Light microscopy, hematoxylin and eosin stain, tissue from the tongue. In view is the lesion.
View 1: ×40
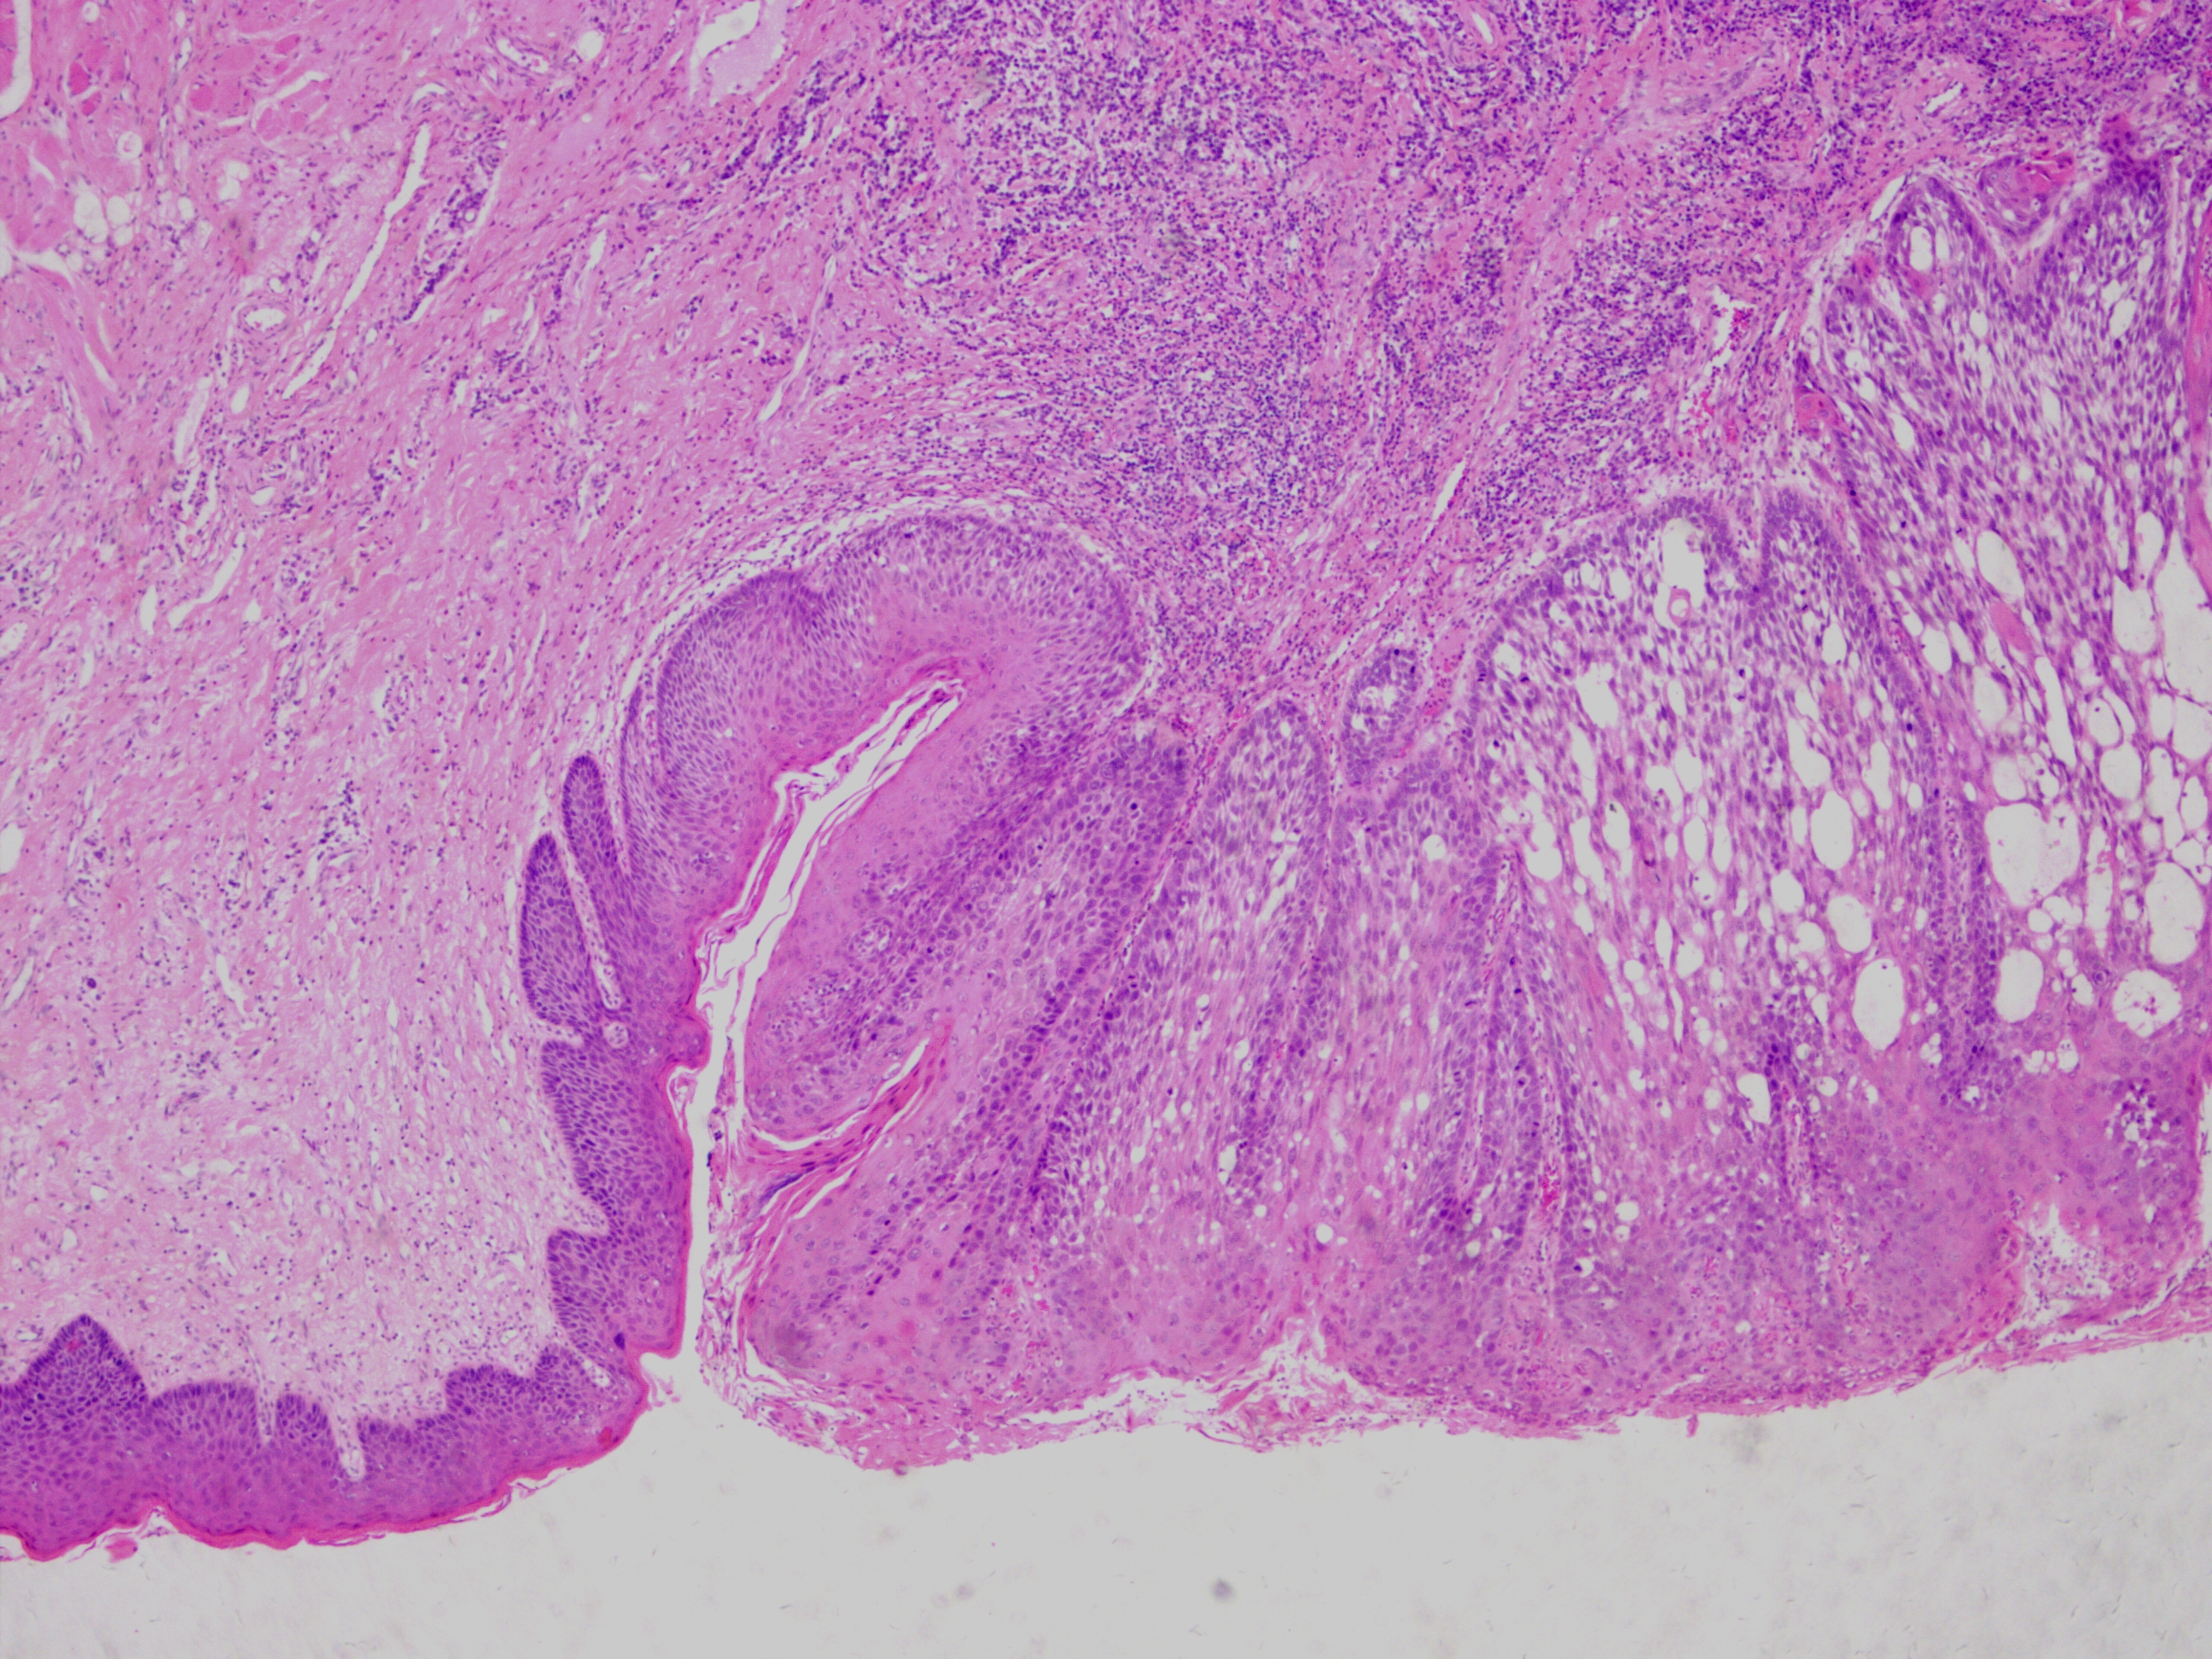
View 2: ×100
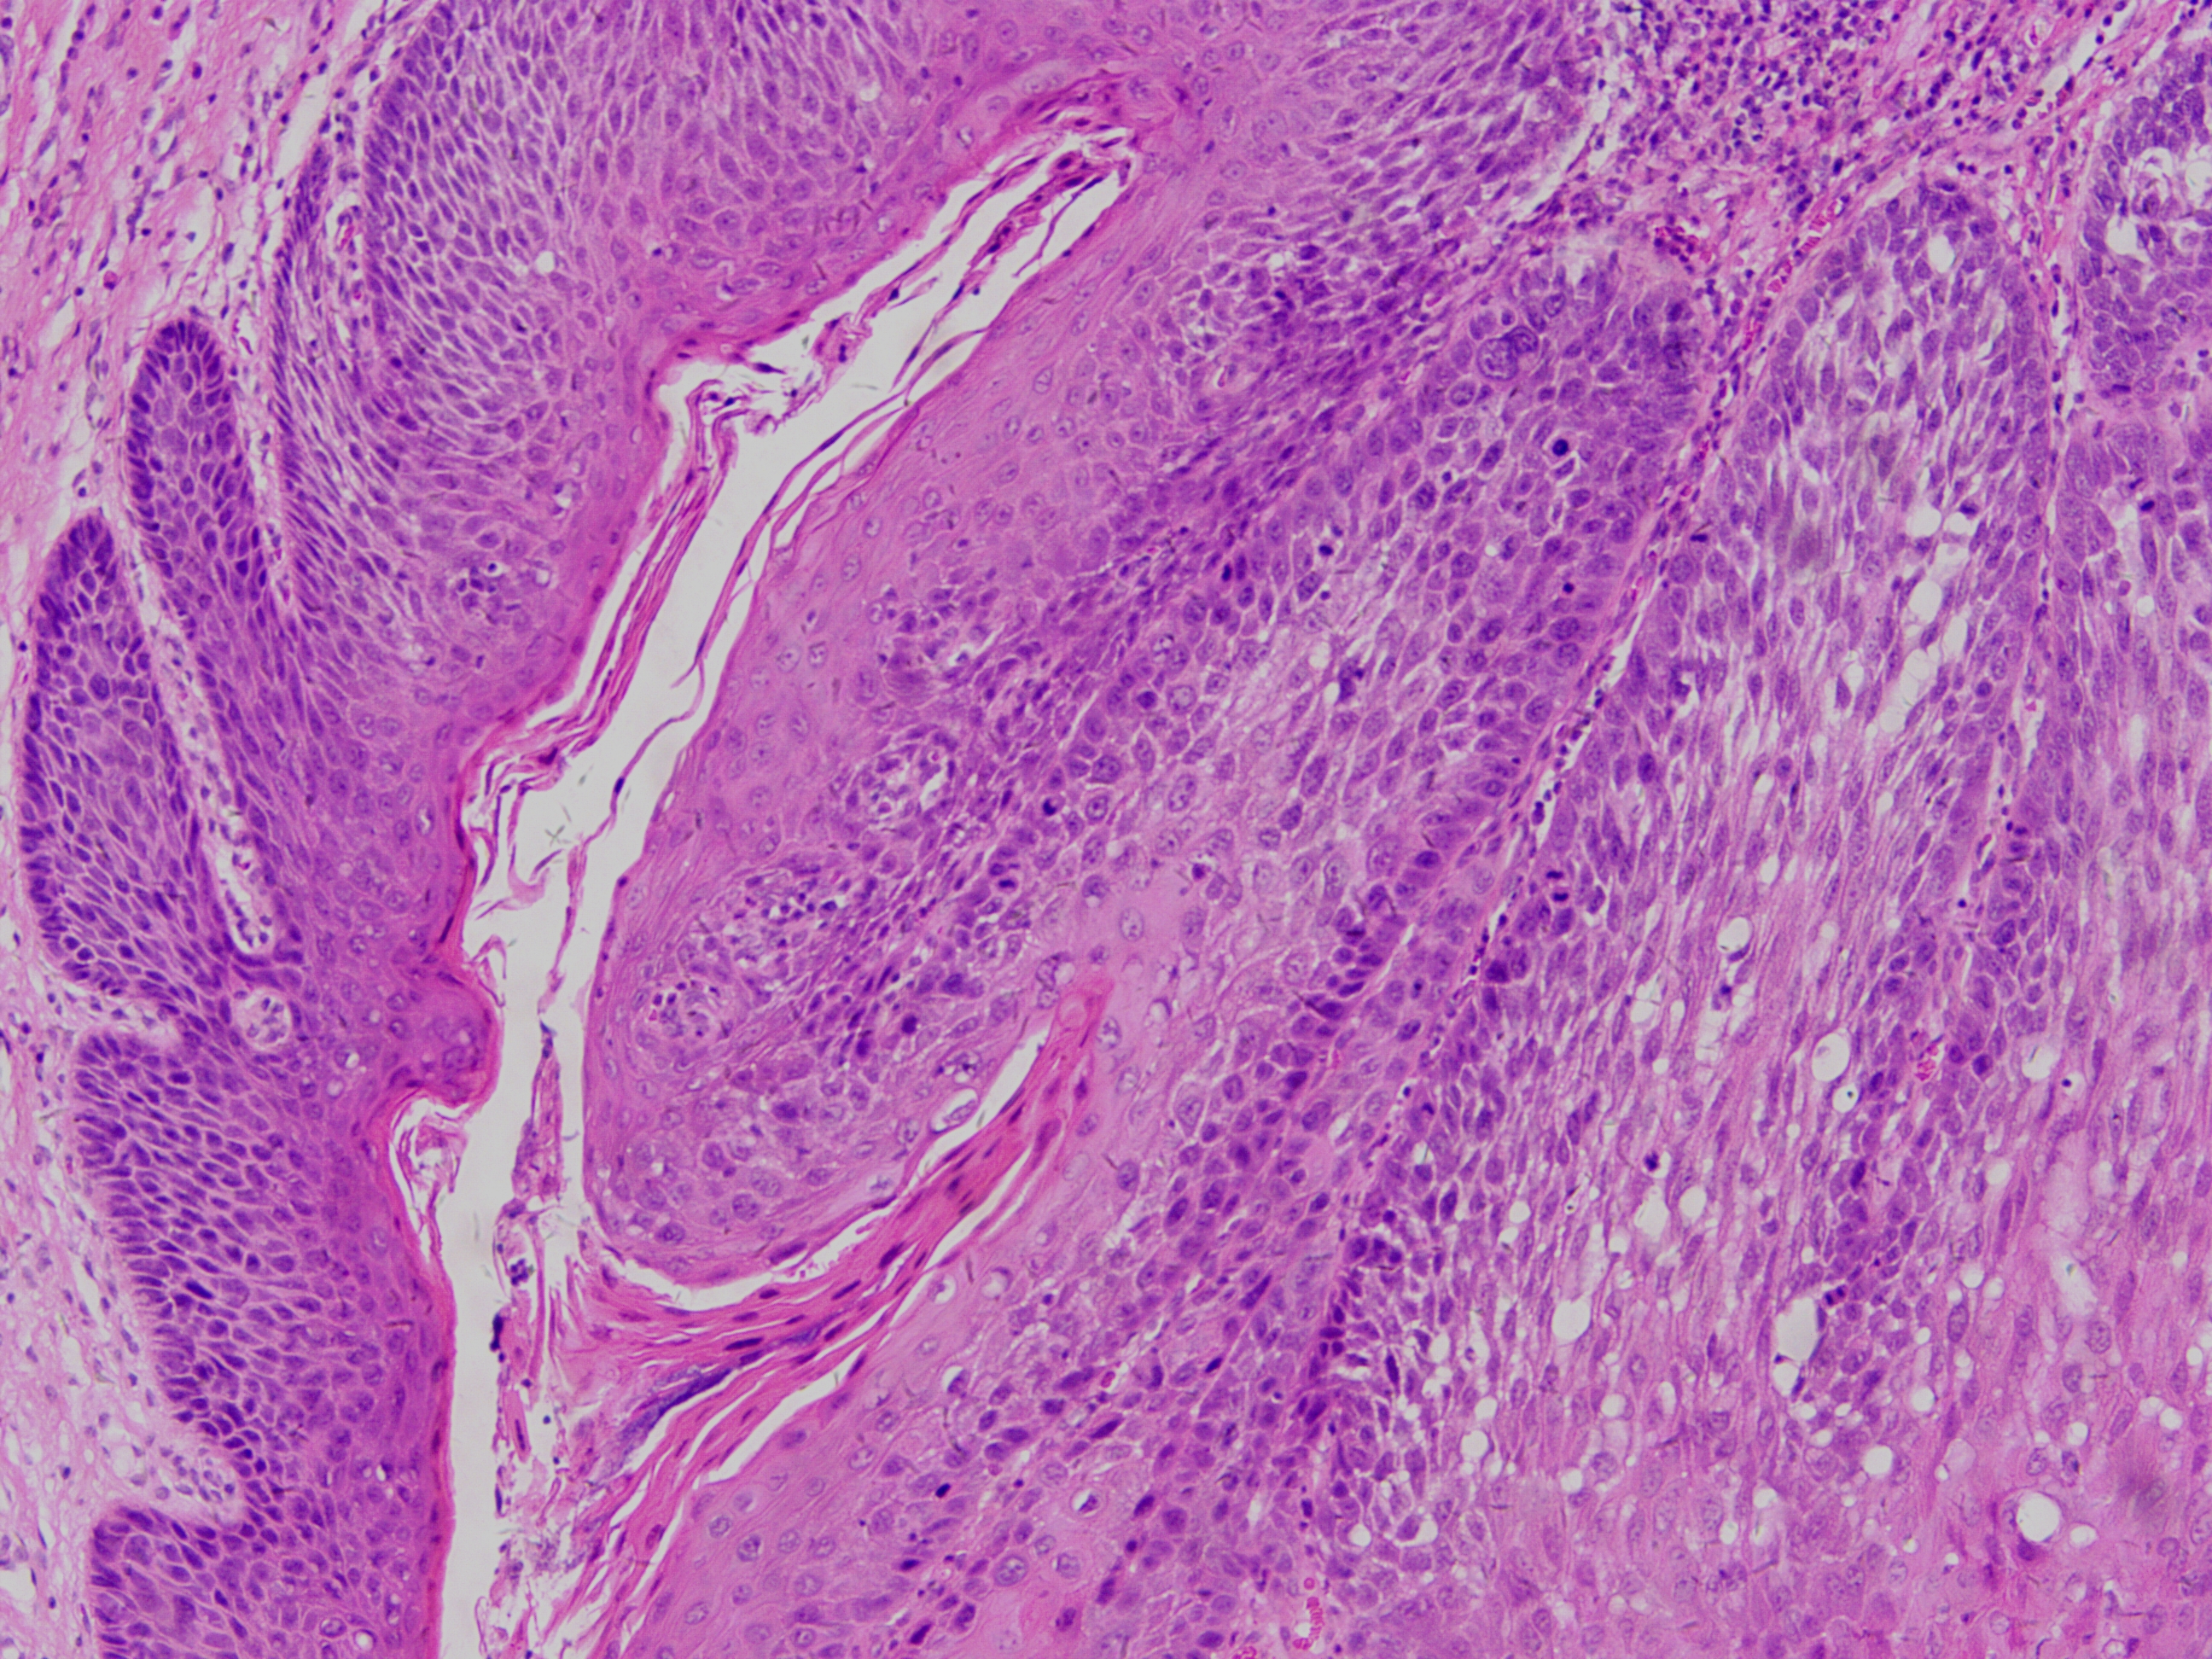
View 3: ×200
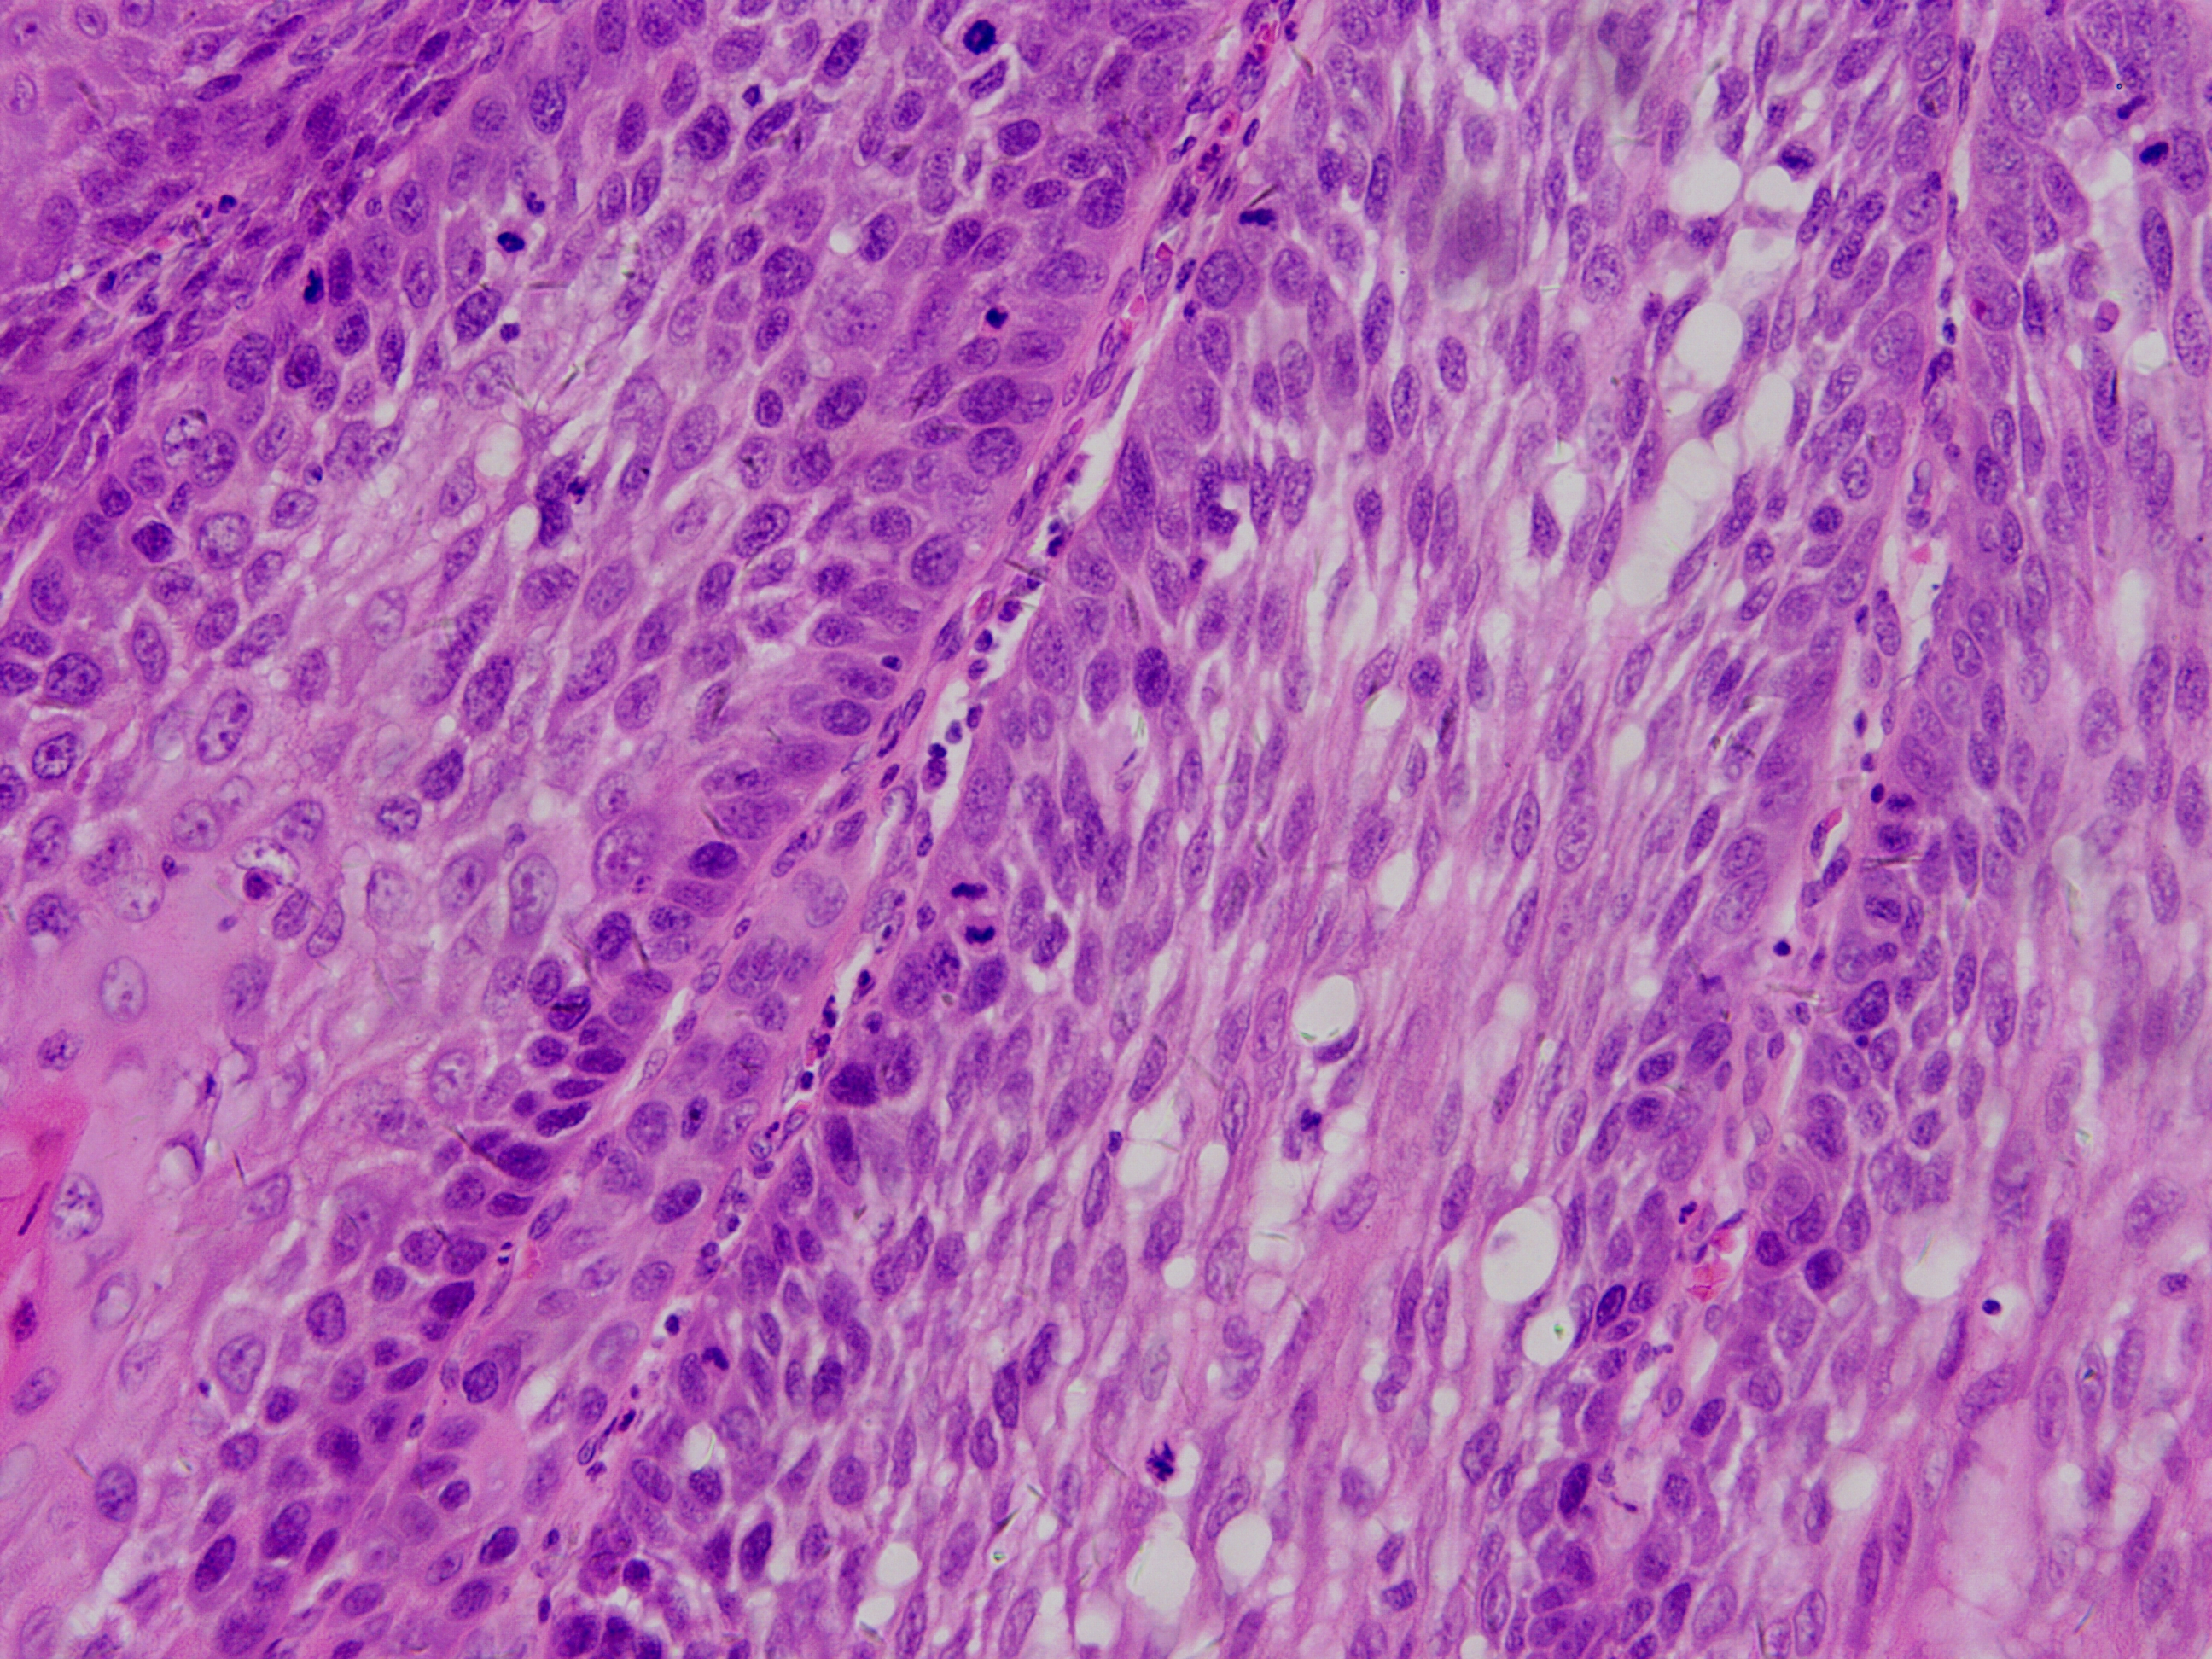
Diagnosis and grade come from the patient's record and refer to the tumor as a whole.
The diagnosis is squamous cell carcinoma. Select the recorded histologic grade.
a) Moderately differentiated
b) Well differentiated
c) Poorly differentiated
Moderately differentiated (option a).